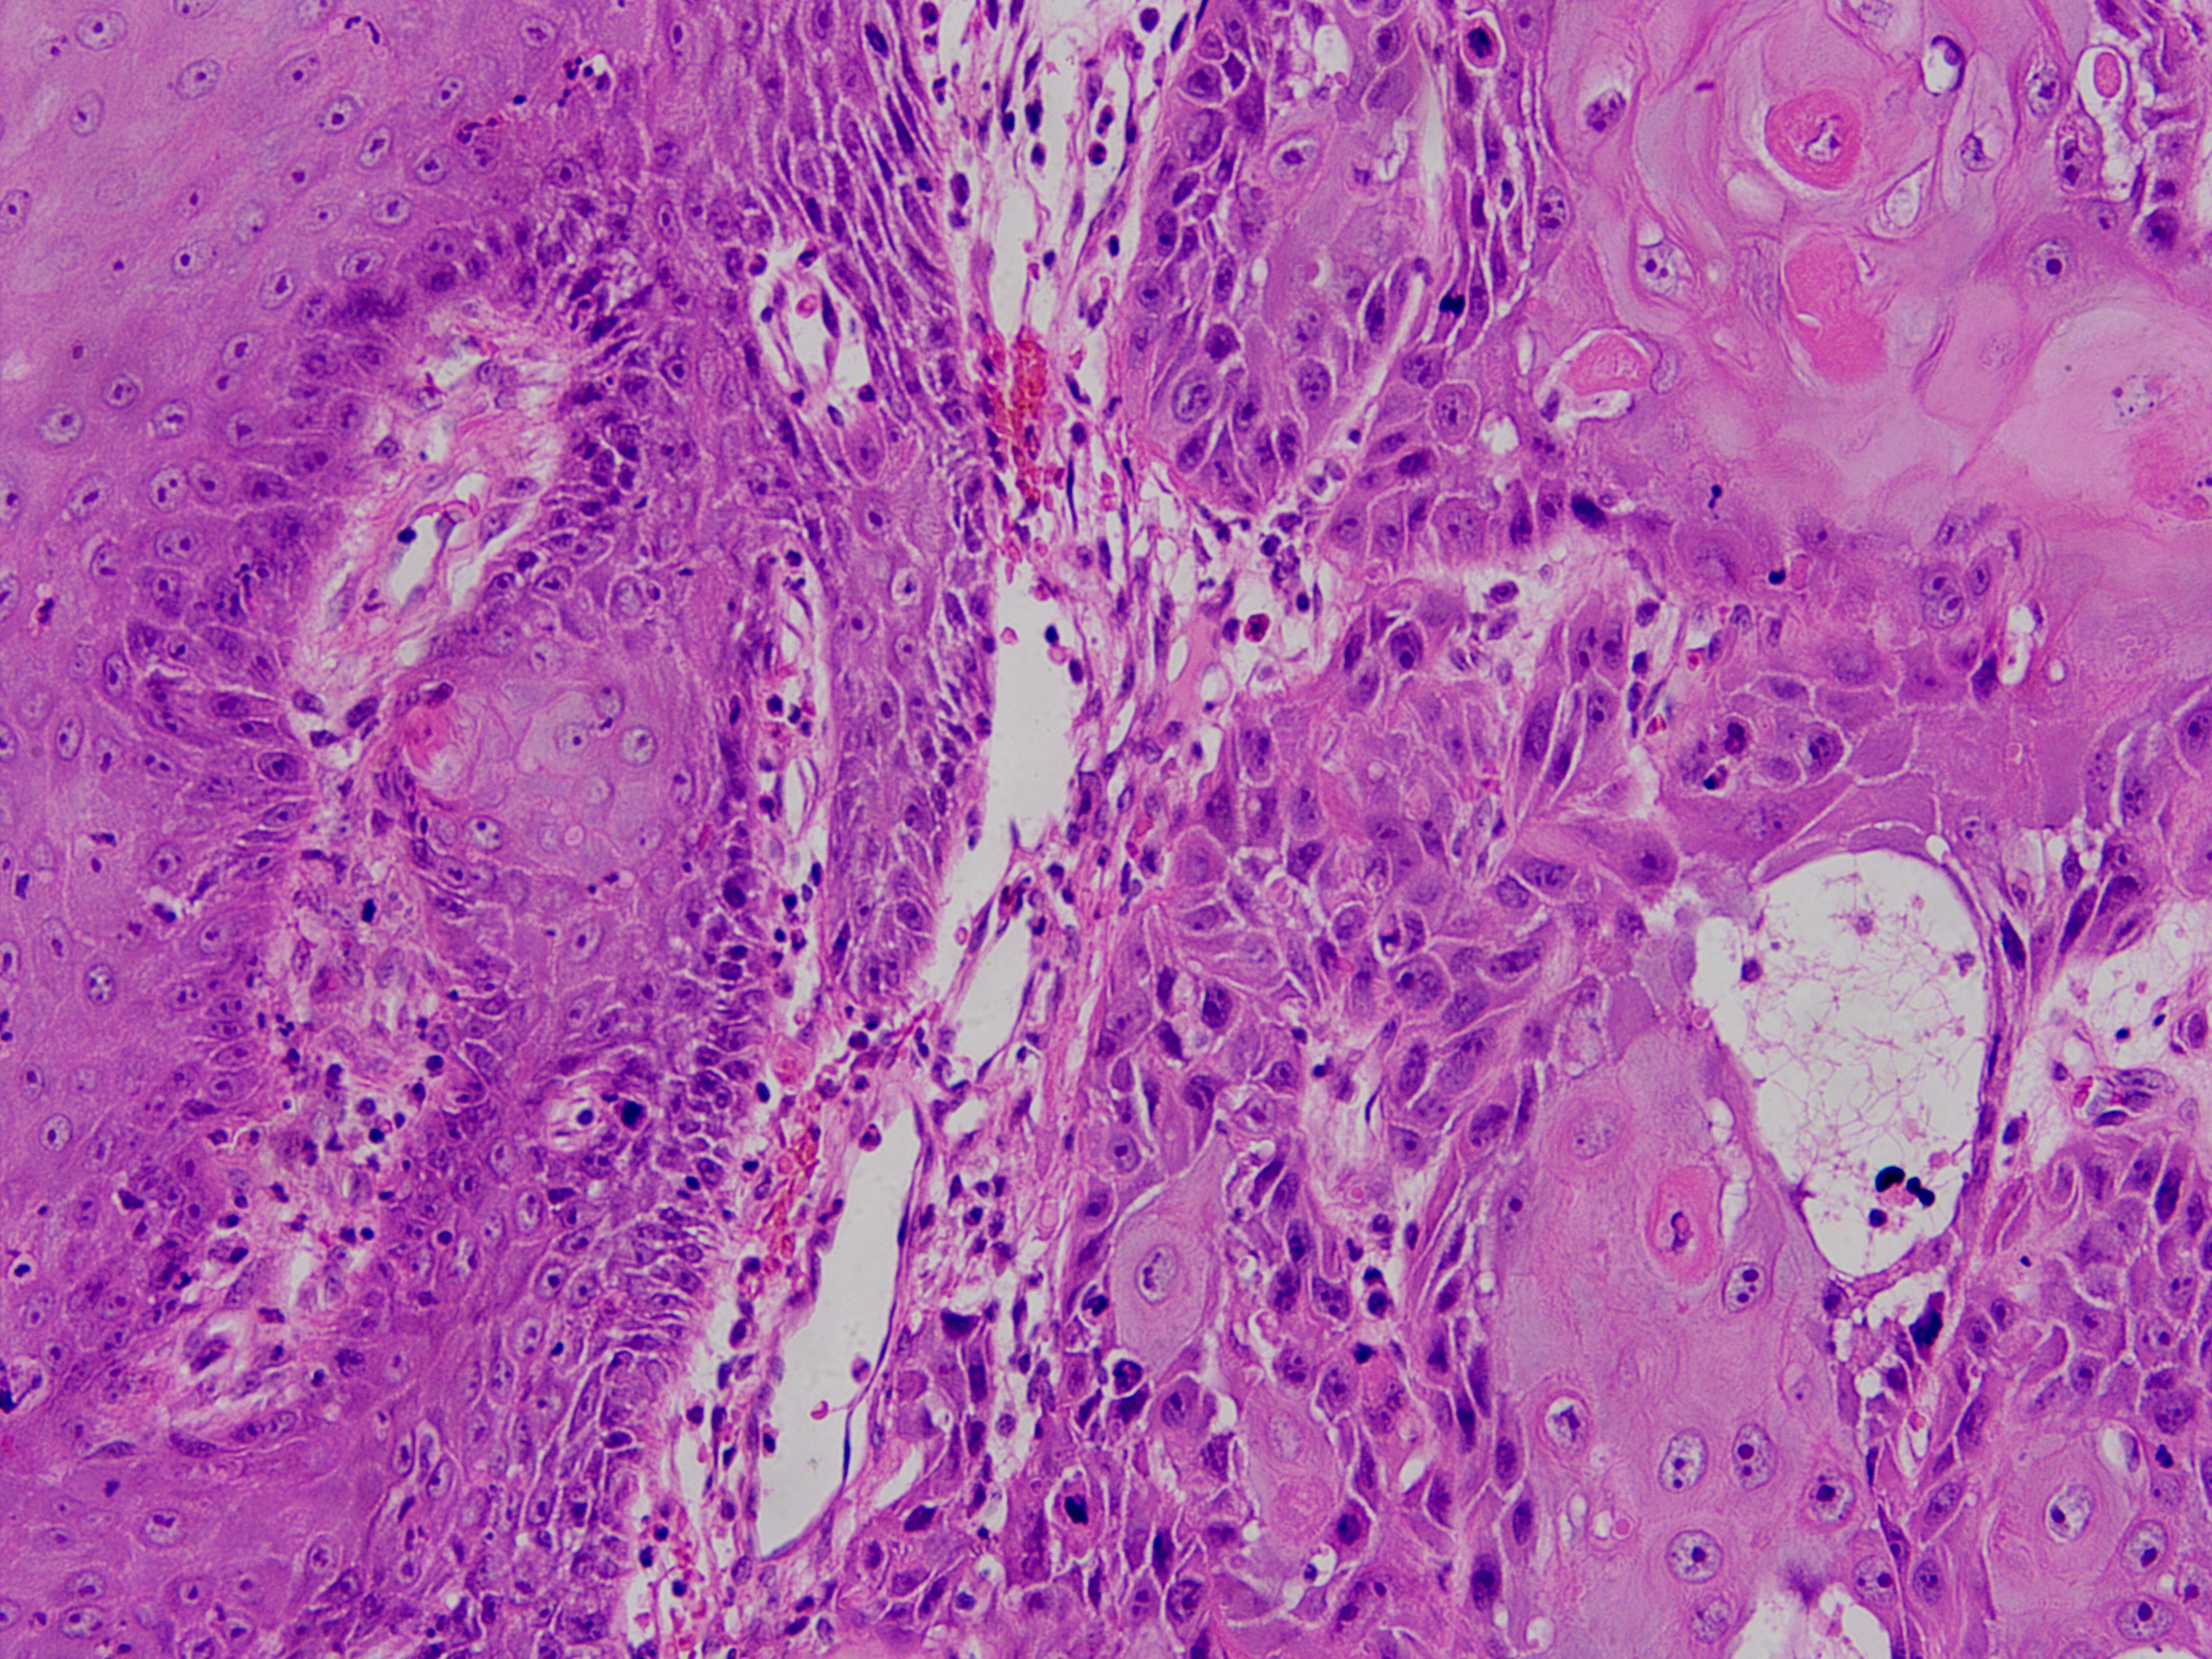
Image 1: H&E stain, 20× objective.
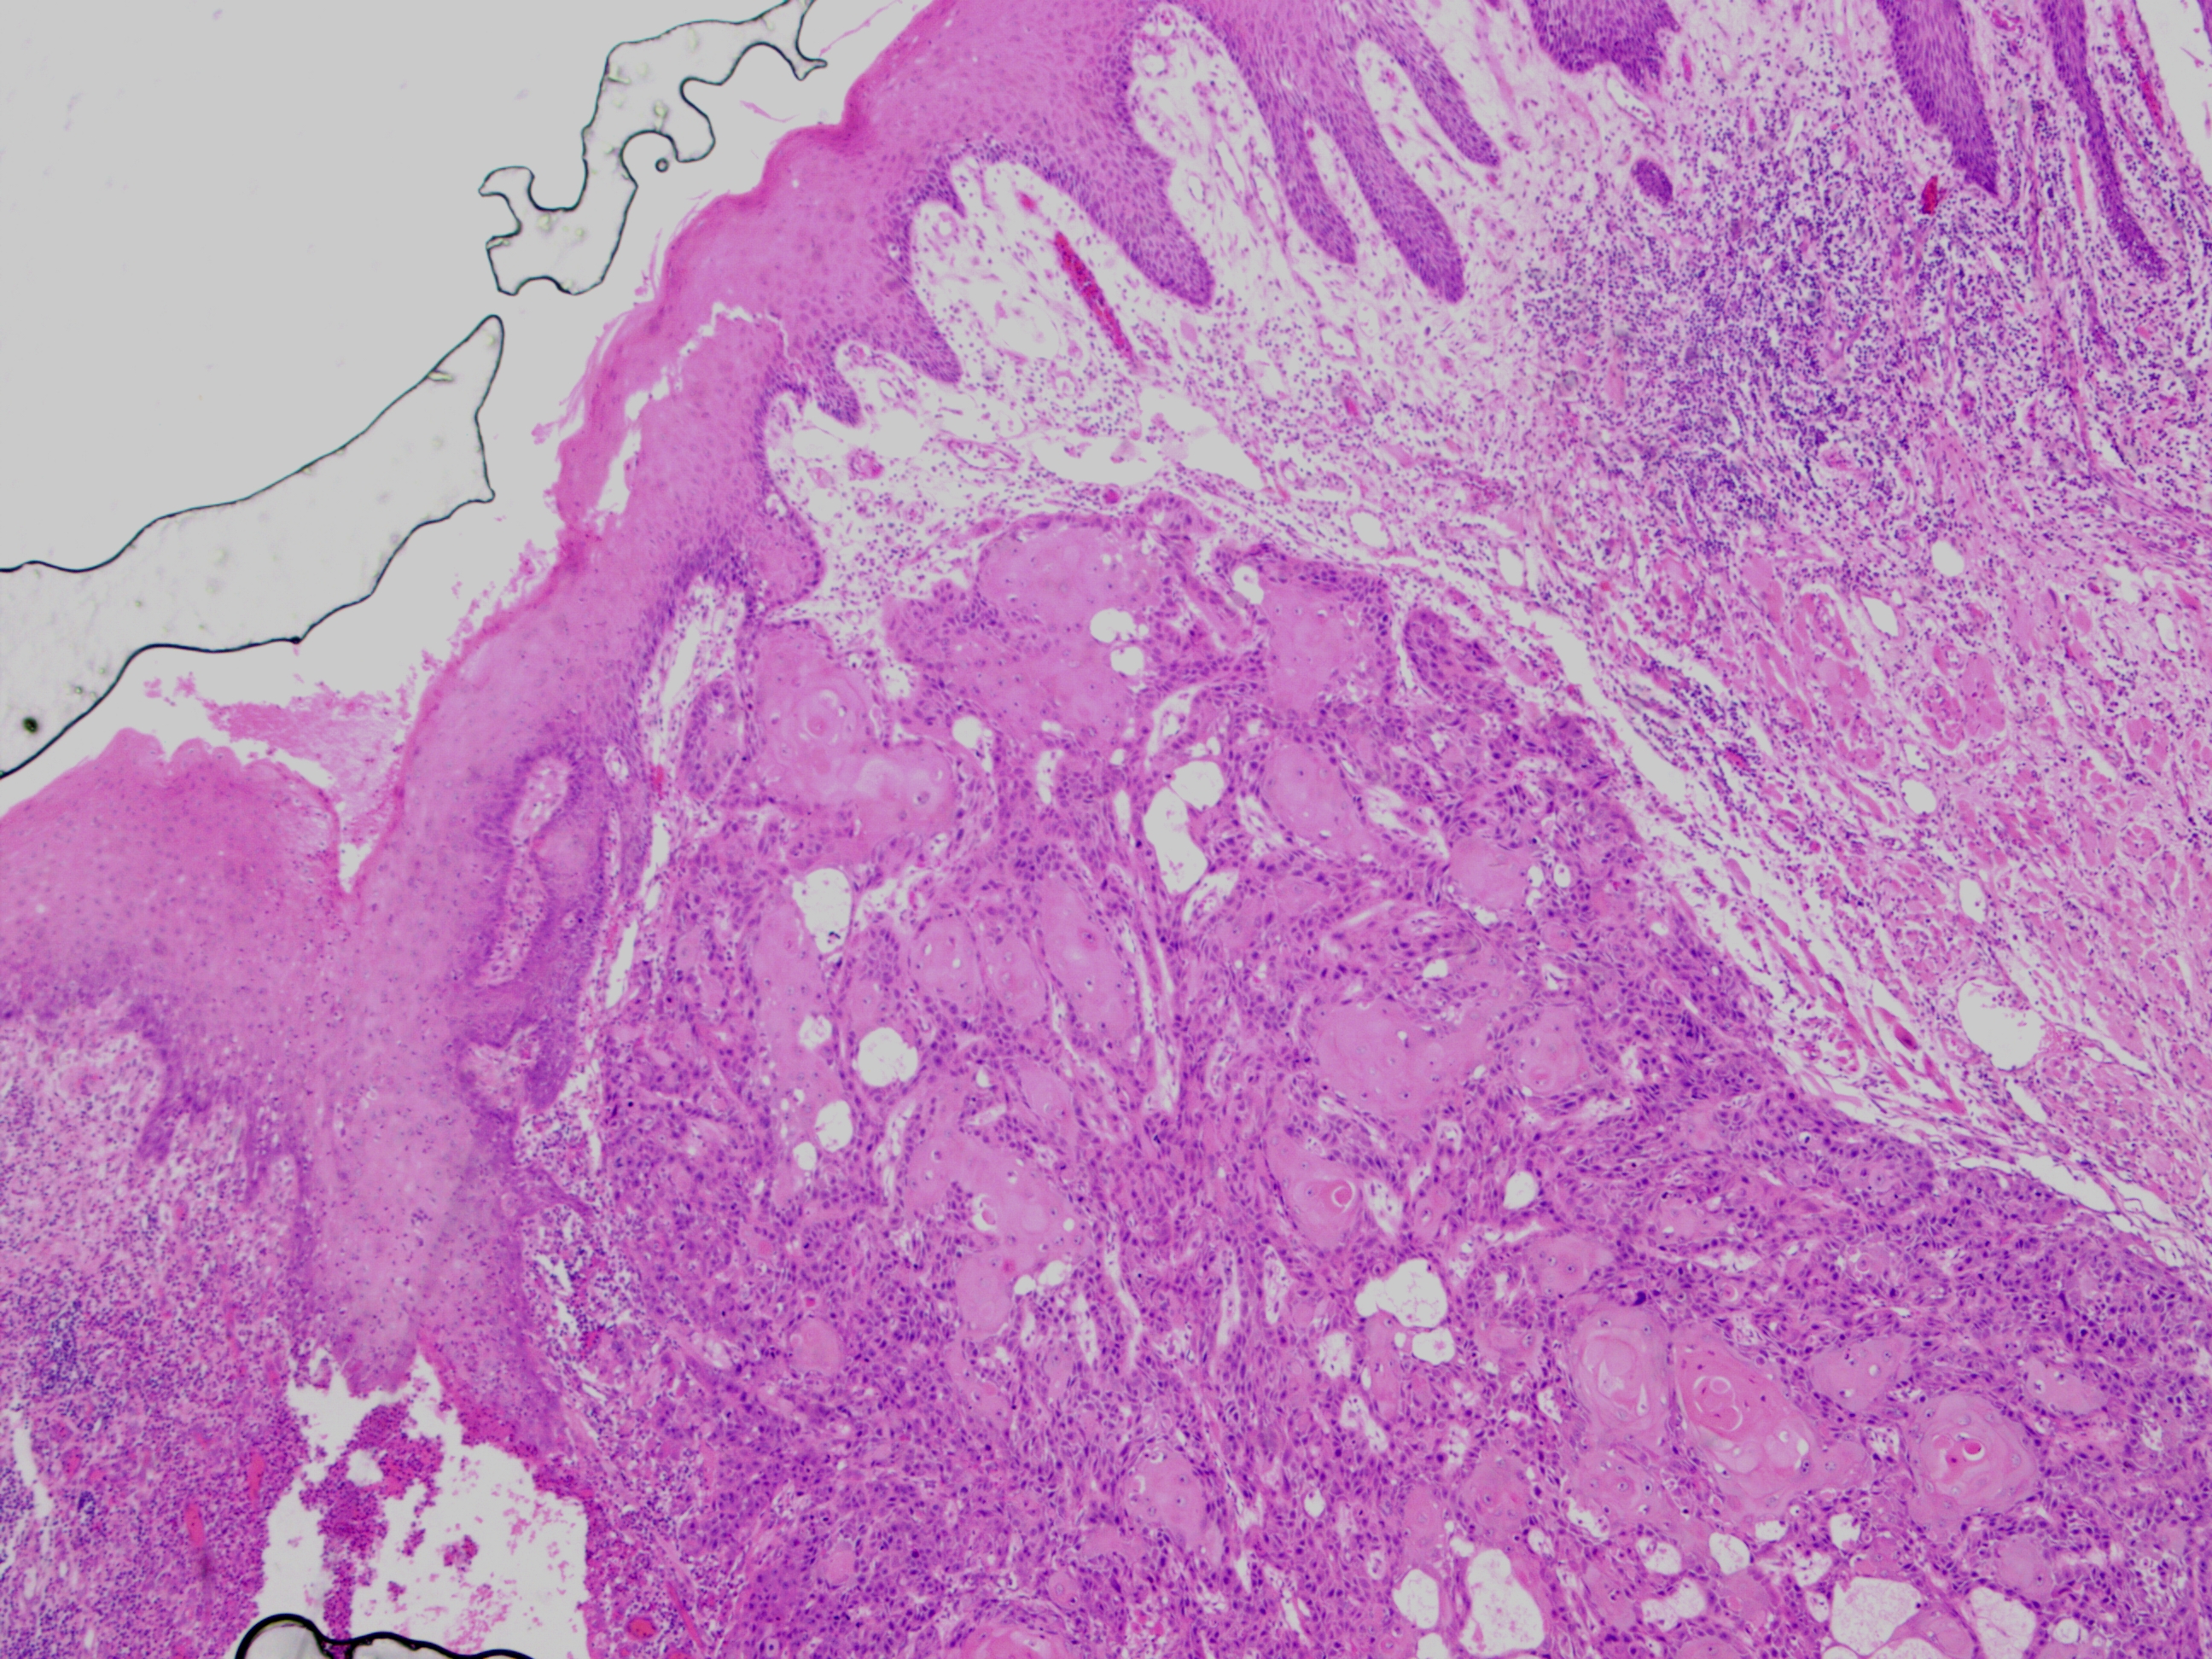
Image 2: H&E stain, 4× objective.
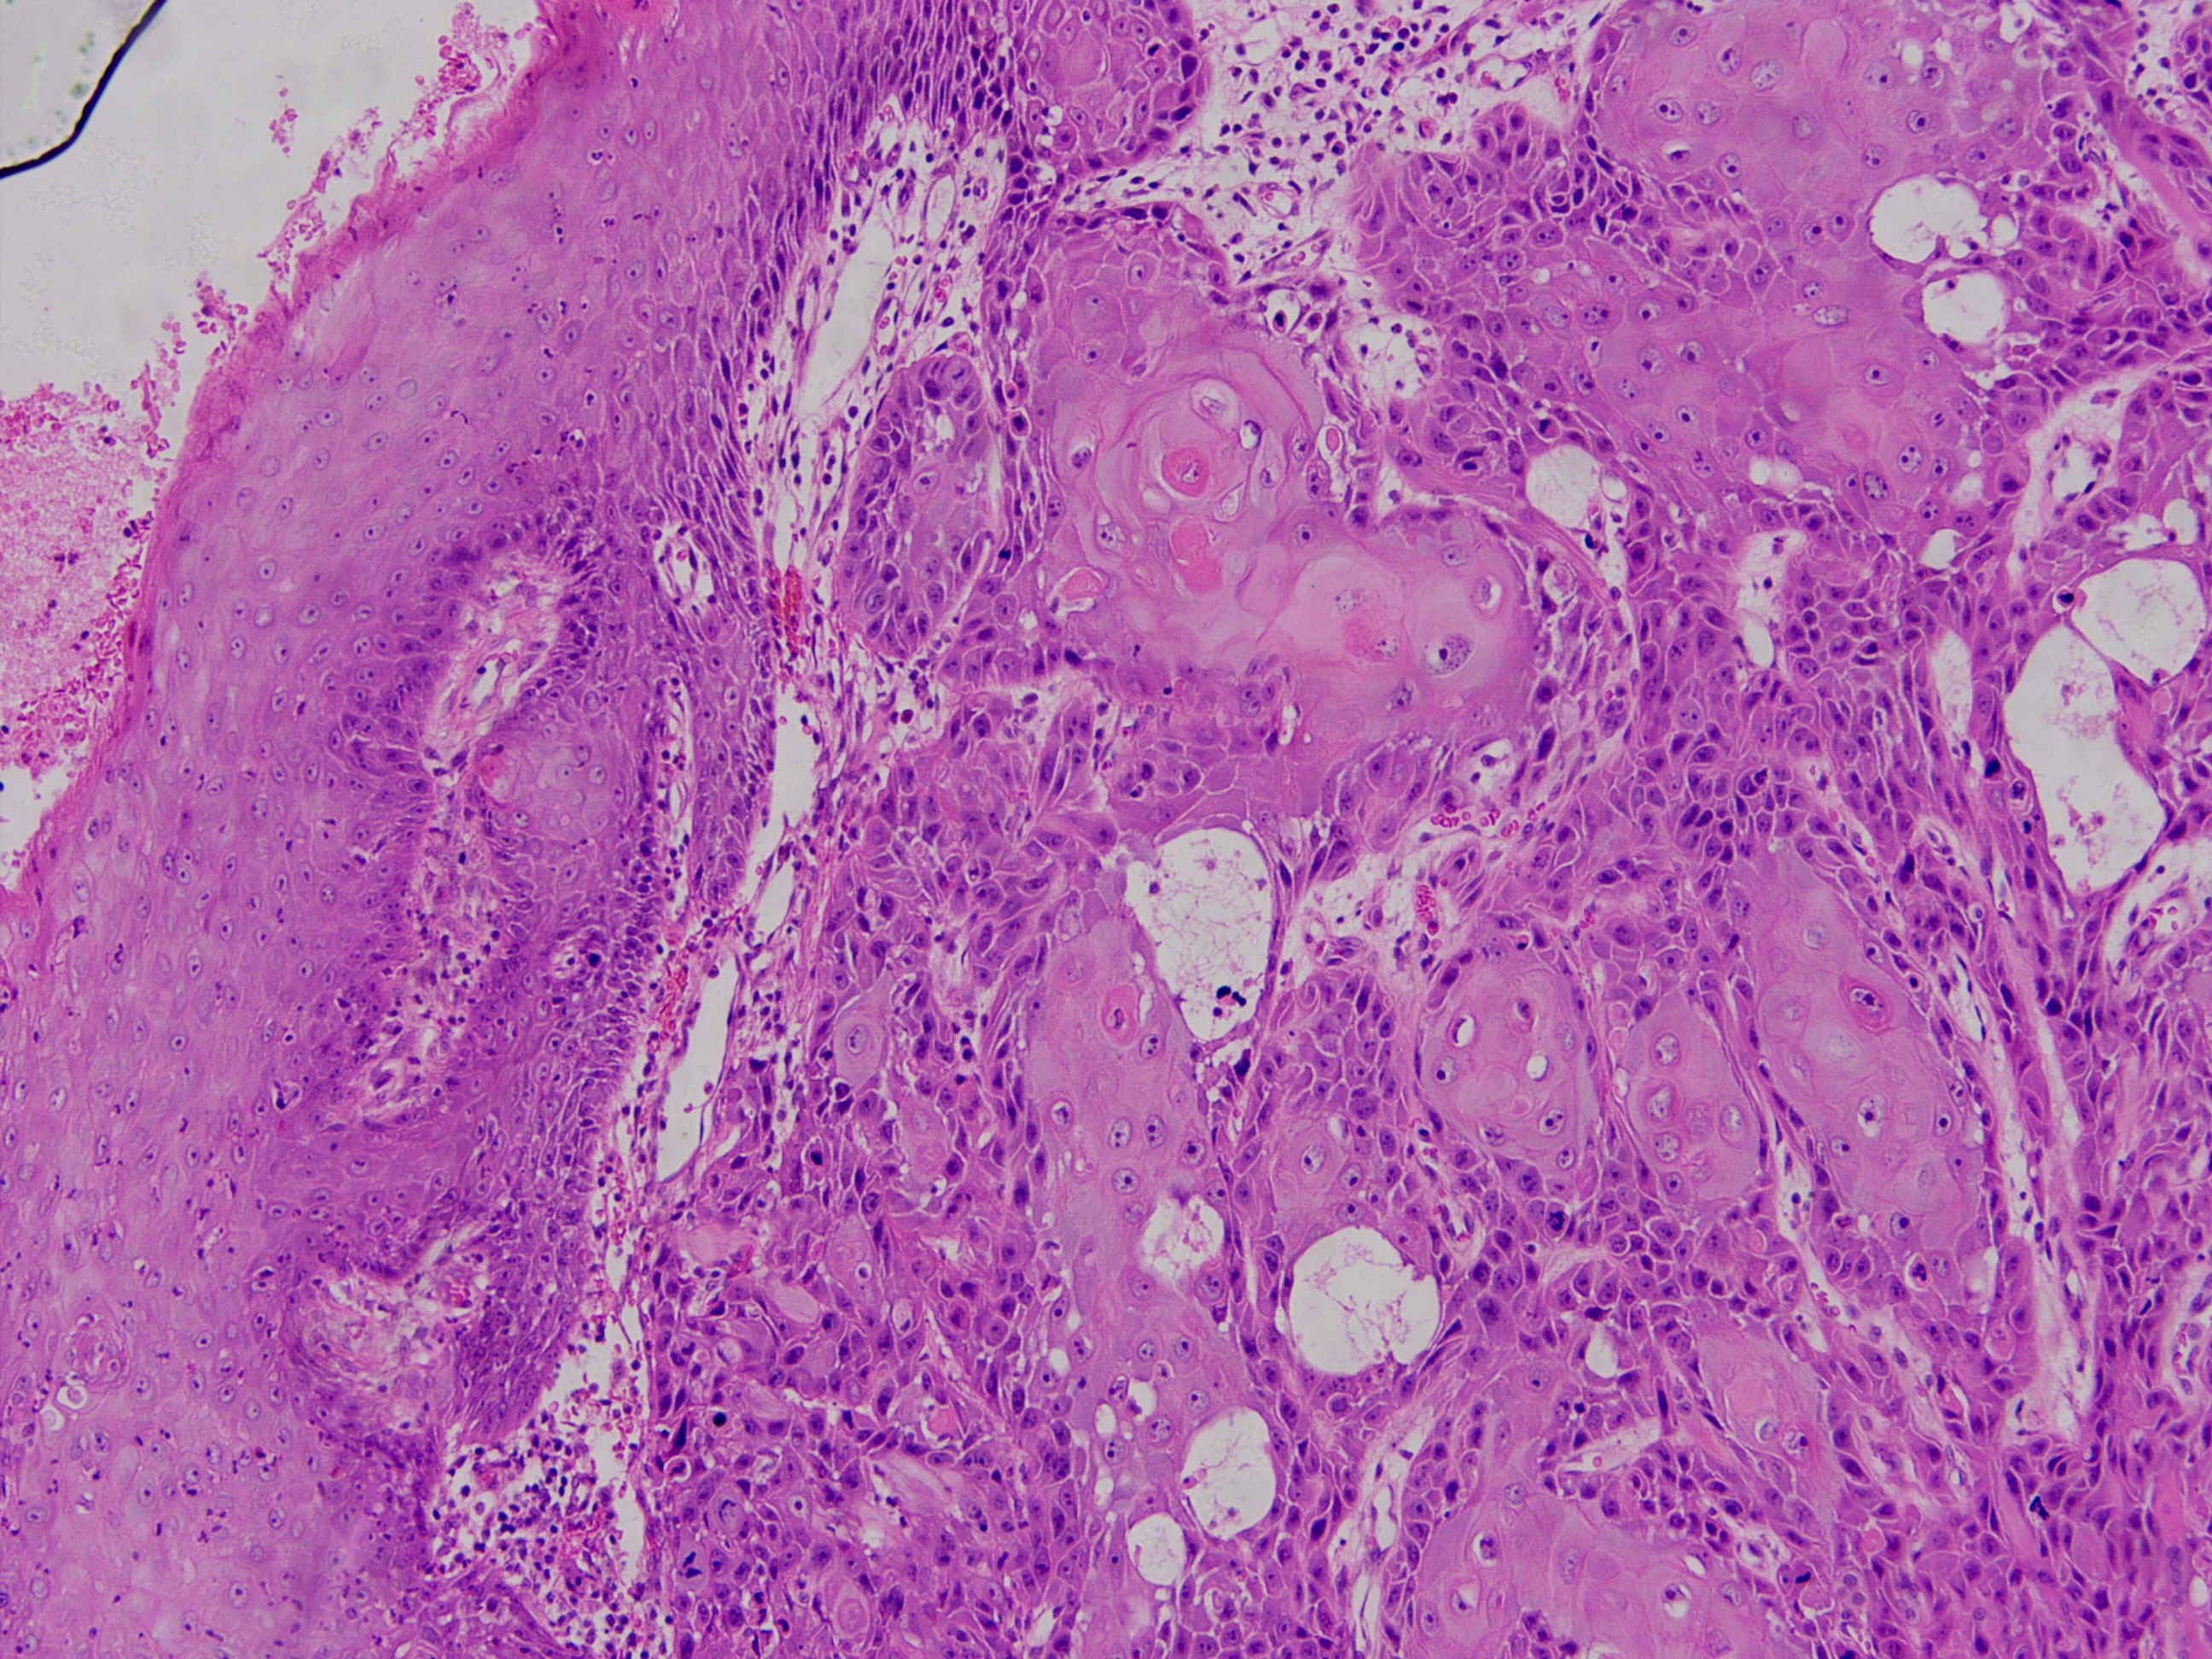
Image 3: H&E stain, 10× objective.
H&E section from the tongue showing the lesion.
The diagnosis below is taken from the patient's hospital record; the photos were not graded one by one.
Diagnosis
Oral squamous cell carcinoma, moderately differentiated.